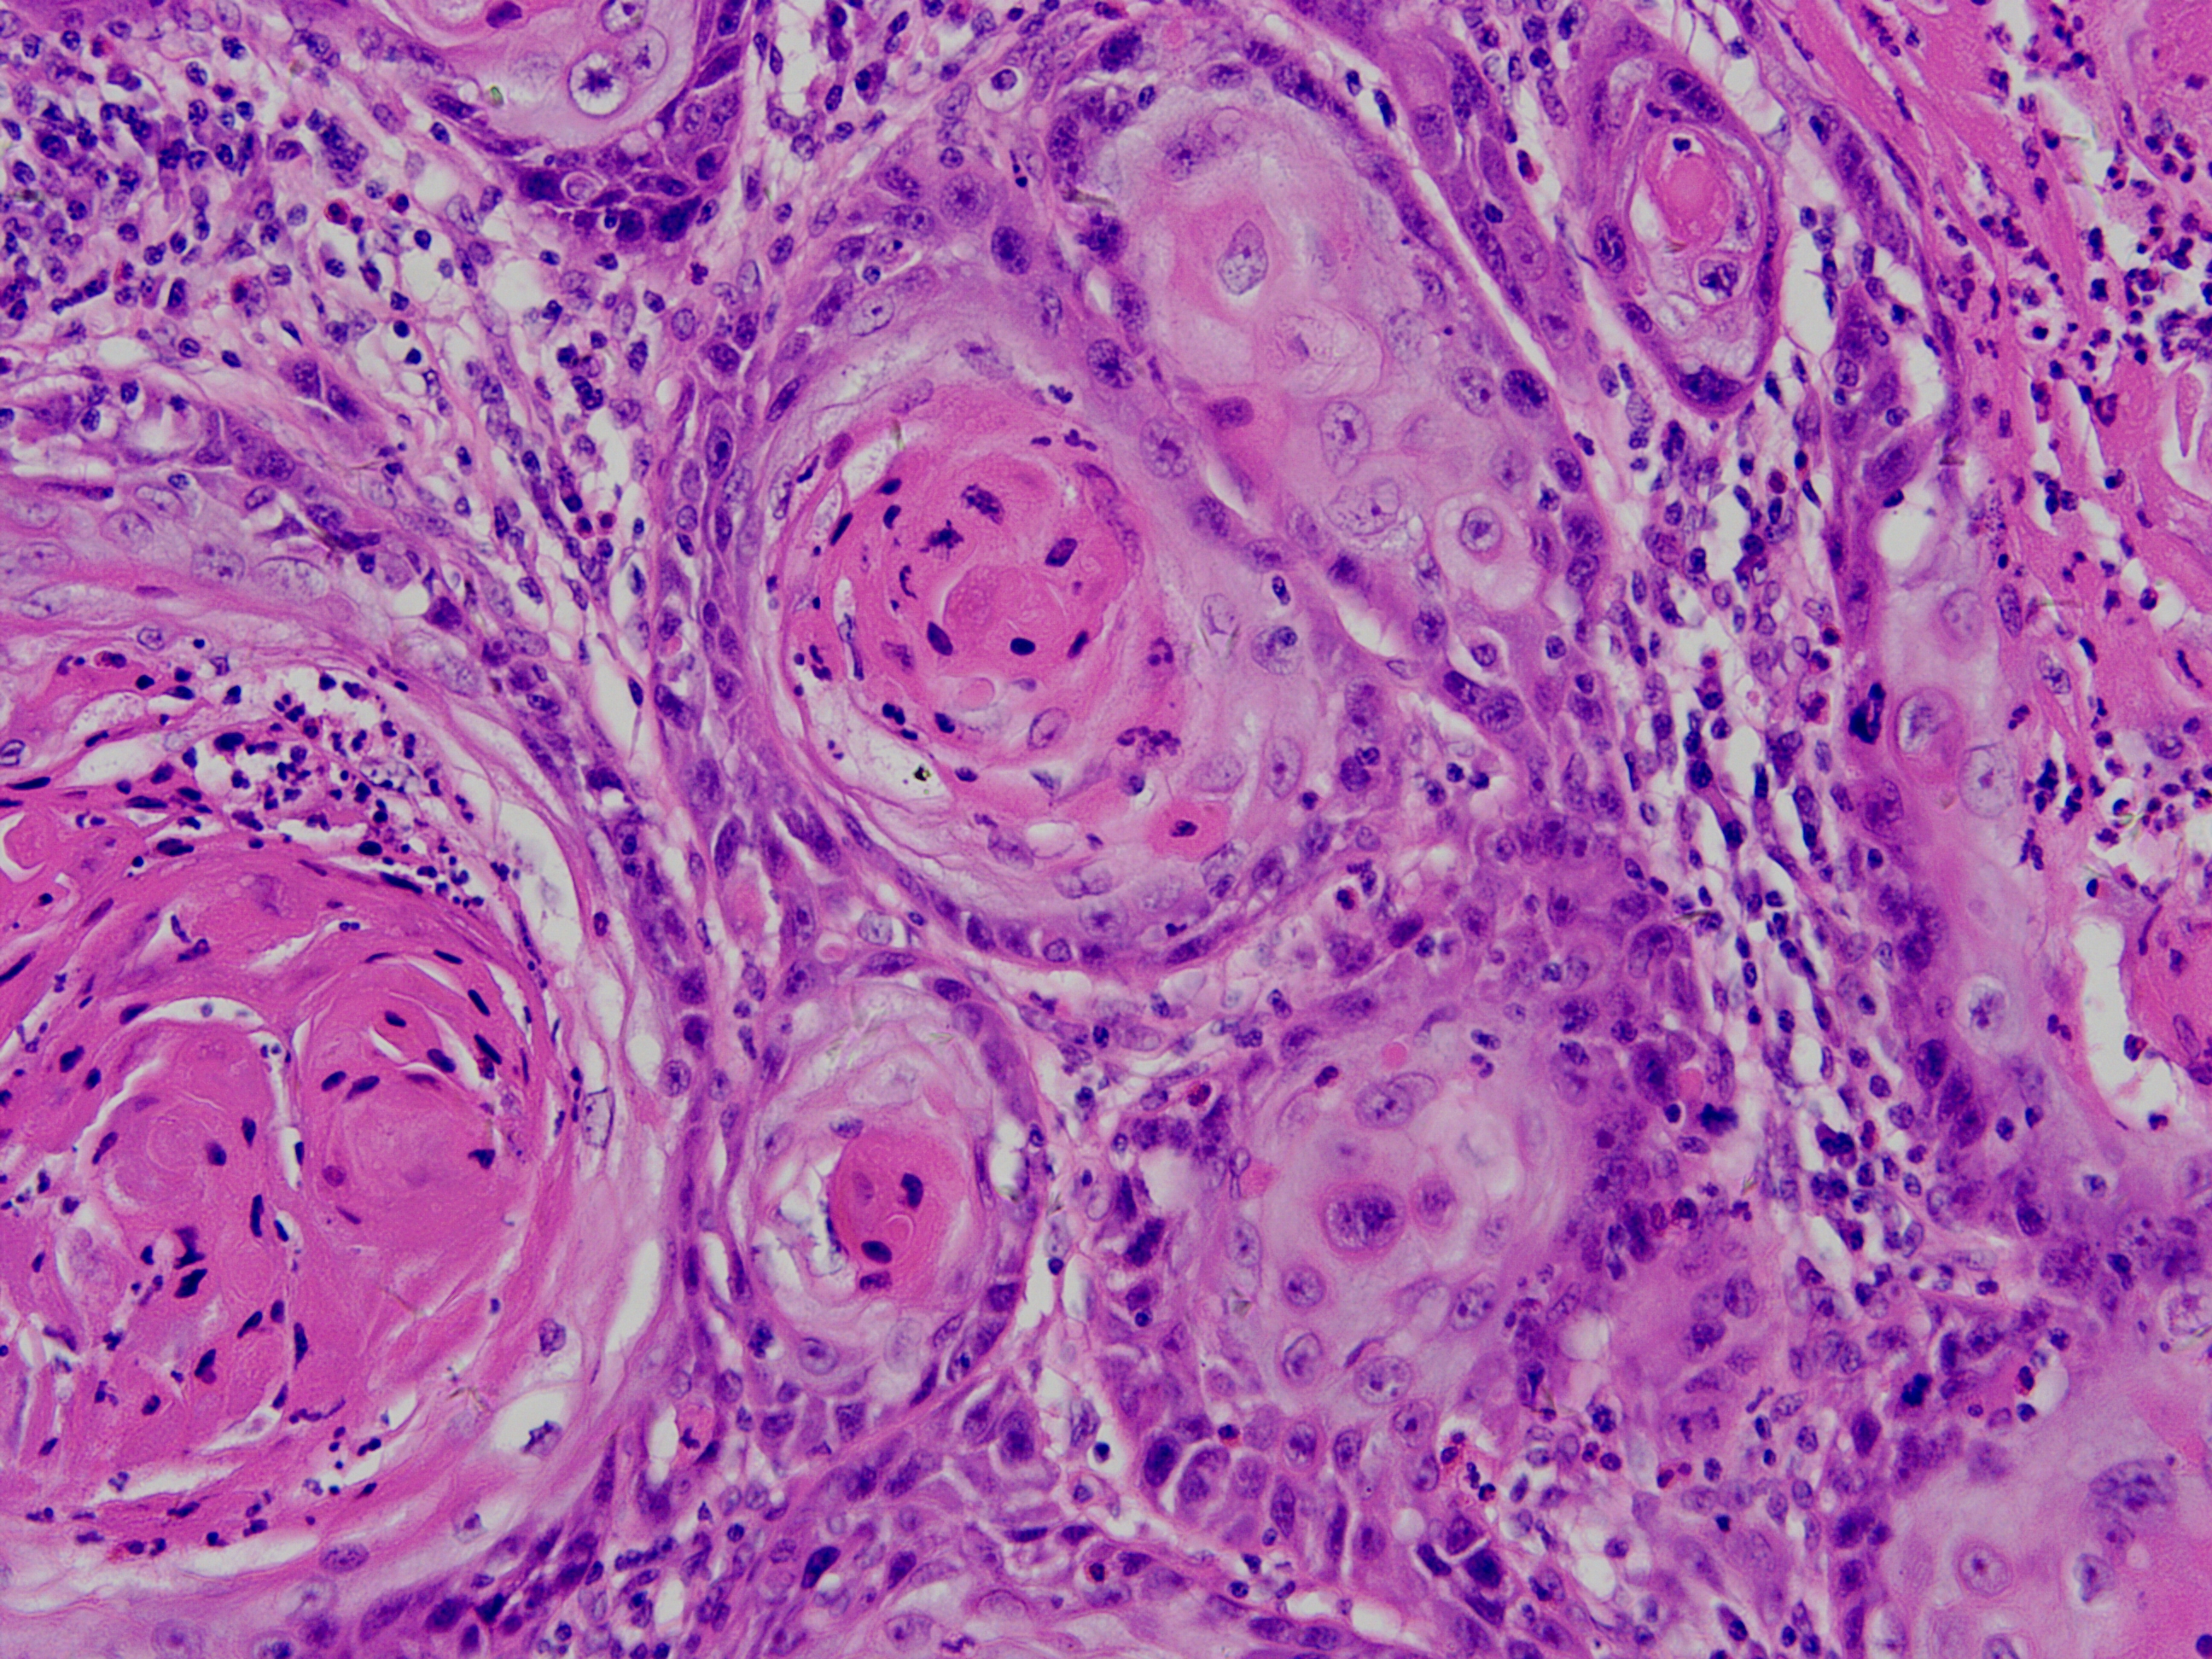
Figure 1. H&E, total magnification 200×.
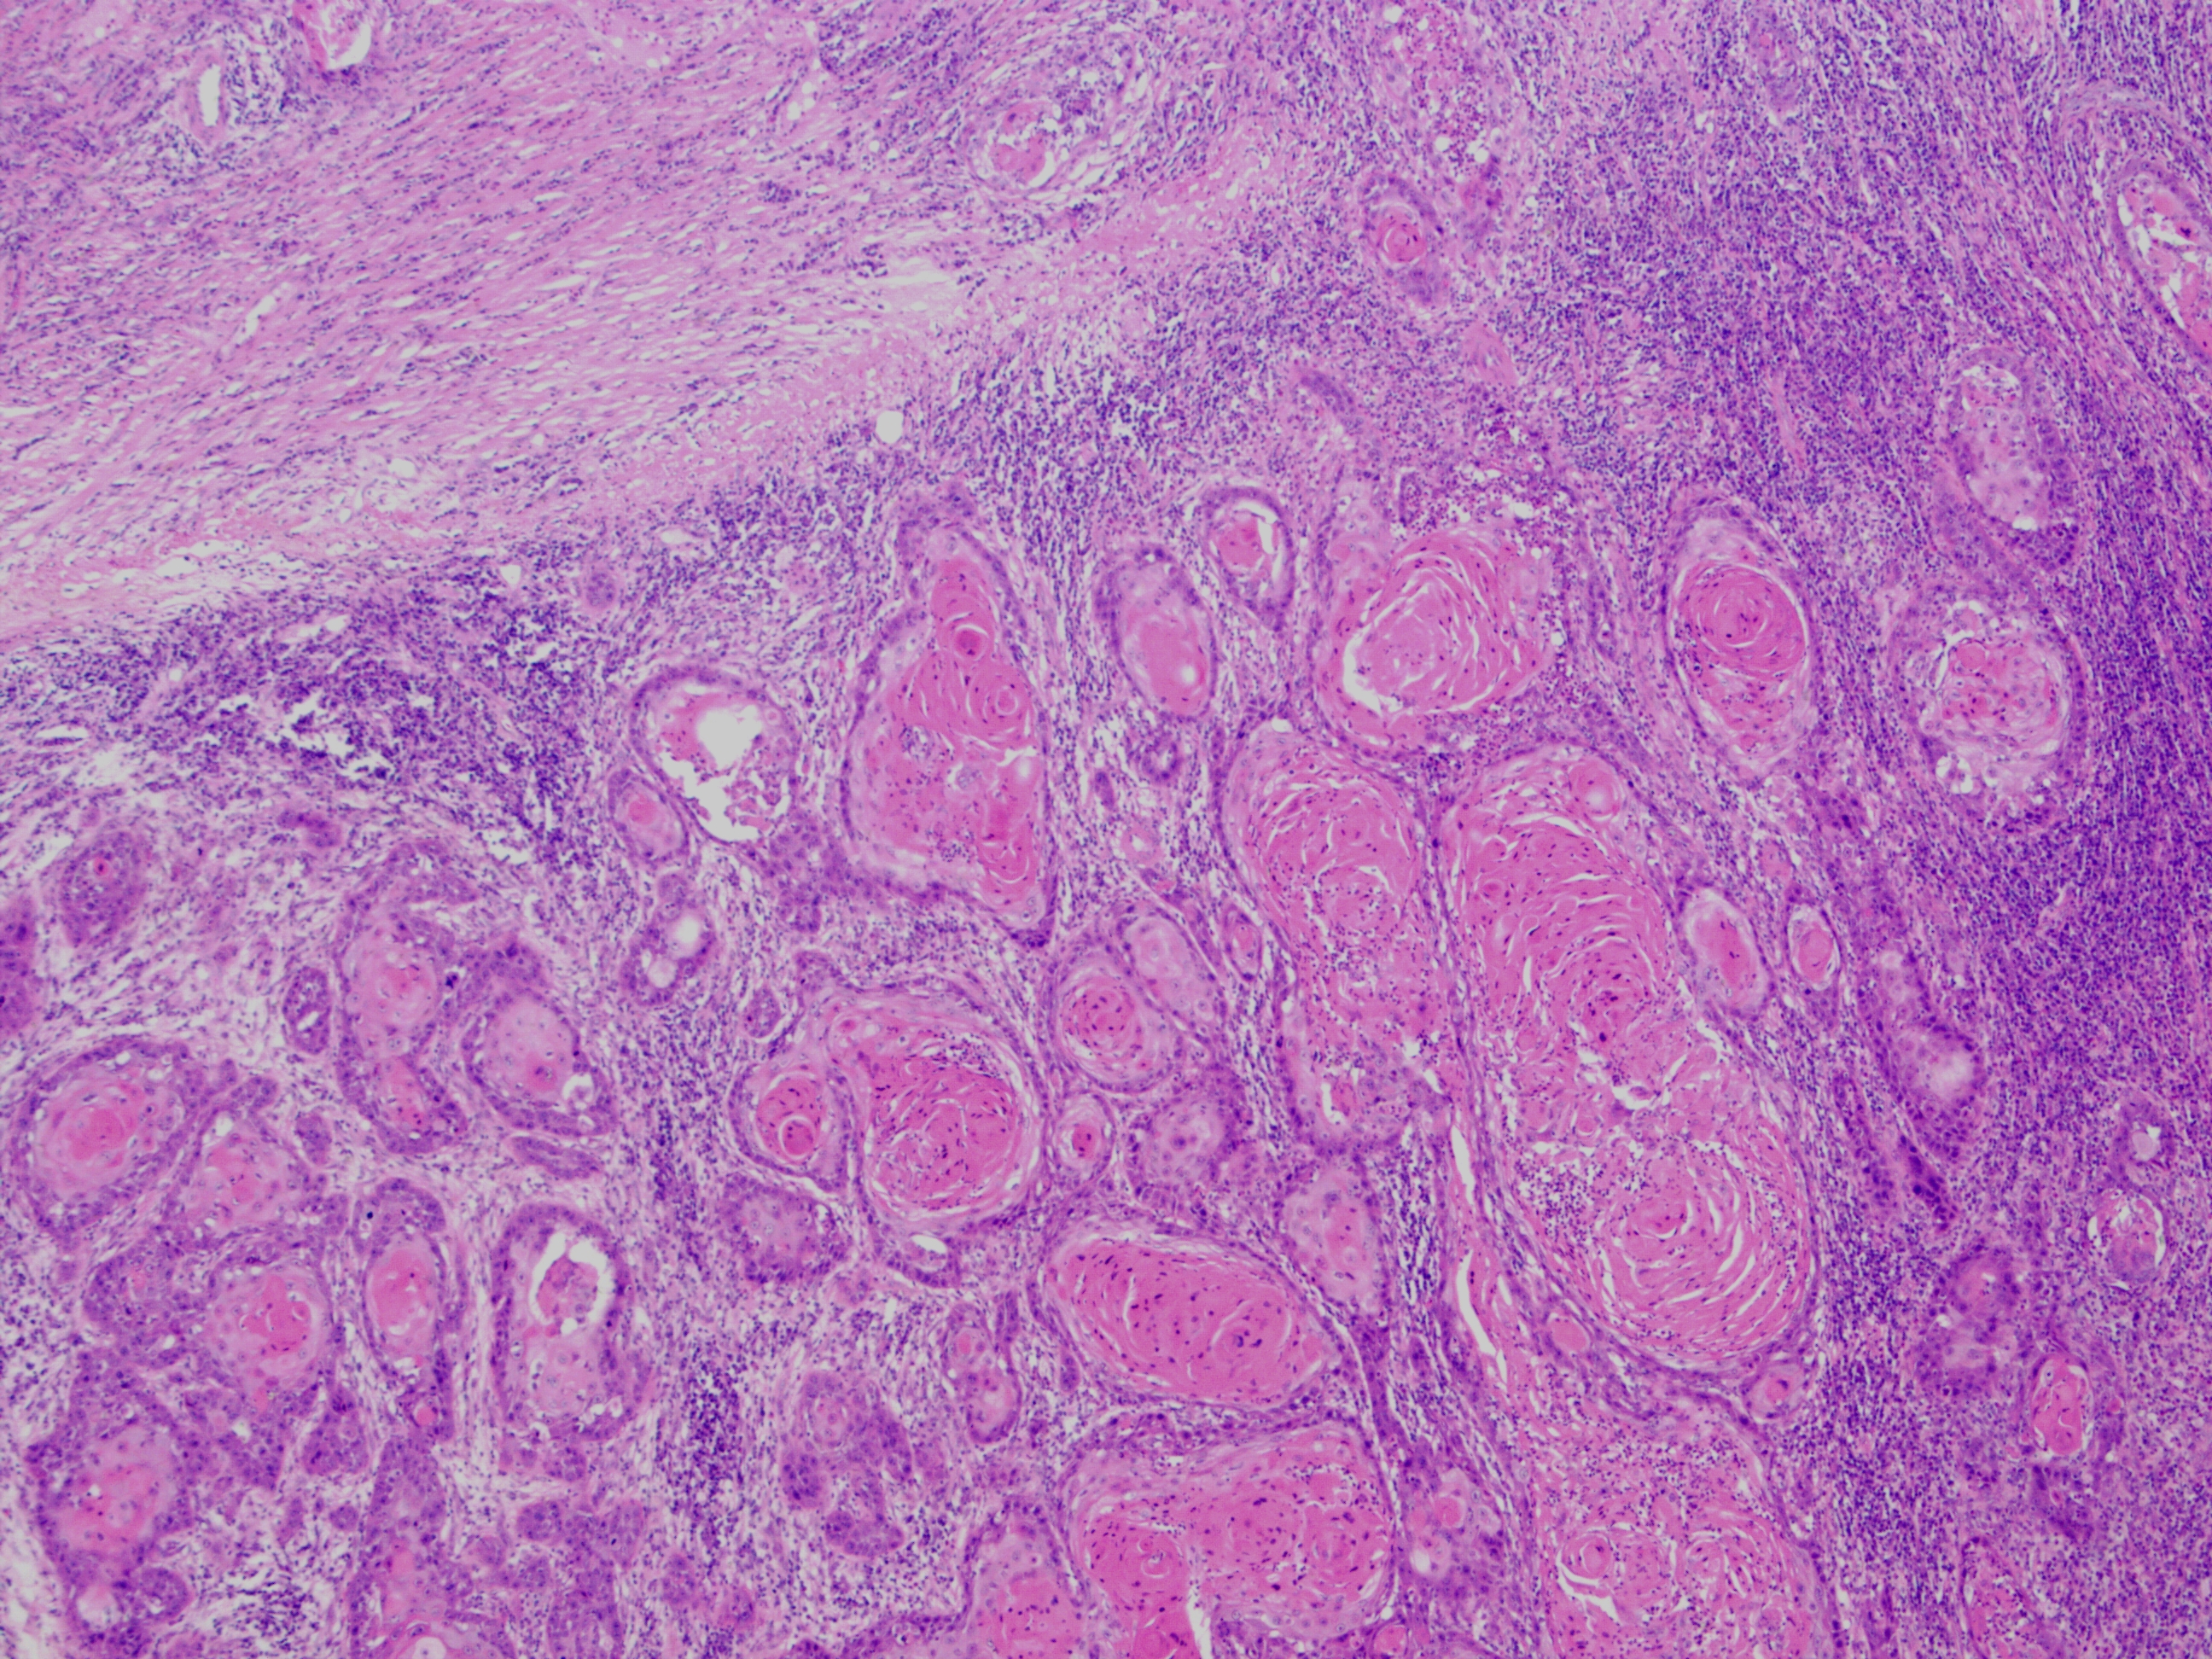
Figure 2. H&E, total magnification 40×.
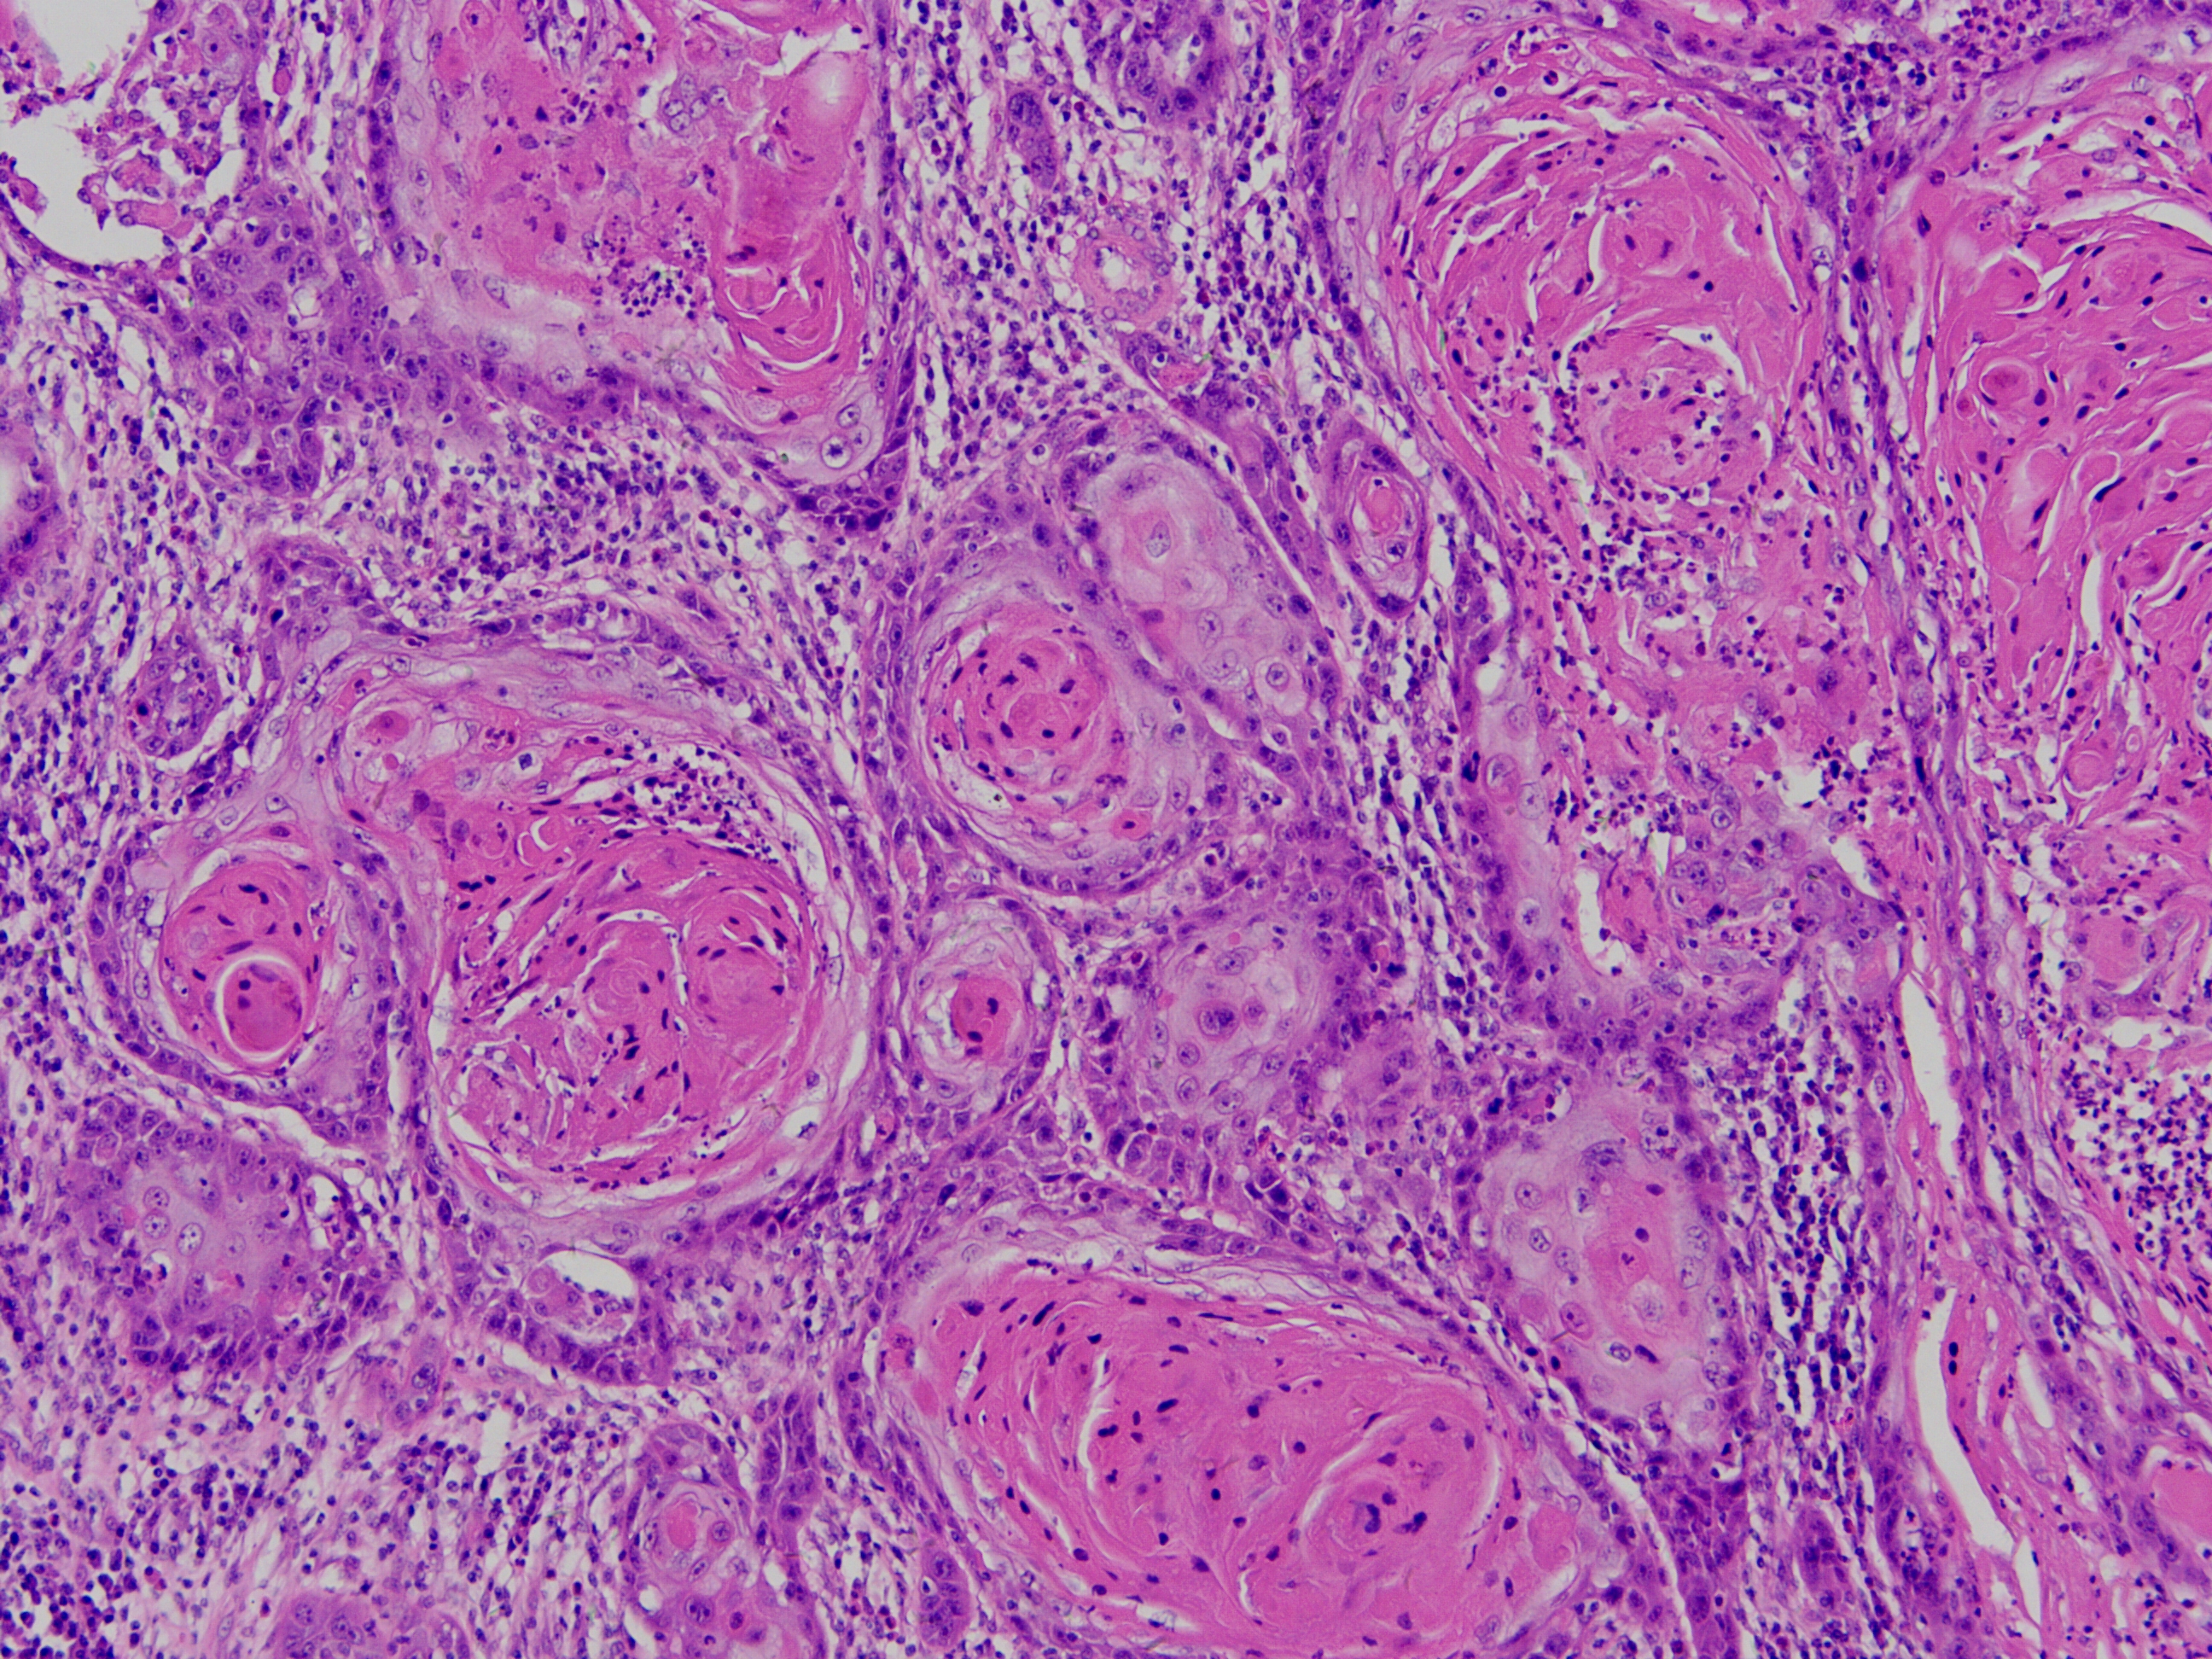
Figure 3. H&E, total magnification 100×.
H&E-stained tissue from a patient who had surgery for a lesion of the gingiva or jaw. The photos show the central part of the tumor.
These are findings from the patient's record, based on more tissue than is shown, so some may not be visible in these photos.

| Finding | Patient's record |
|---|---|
| Diagnosis | oral squamous cell carcinoma |
| Histologic grade | moderately differentiated |
| Perineural invasion | not recorded |
| Vascular invasion | not recorded |
| Regional lymph node metastasis | present |
| Surgical margin | clear of tumor |